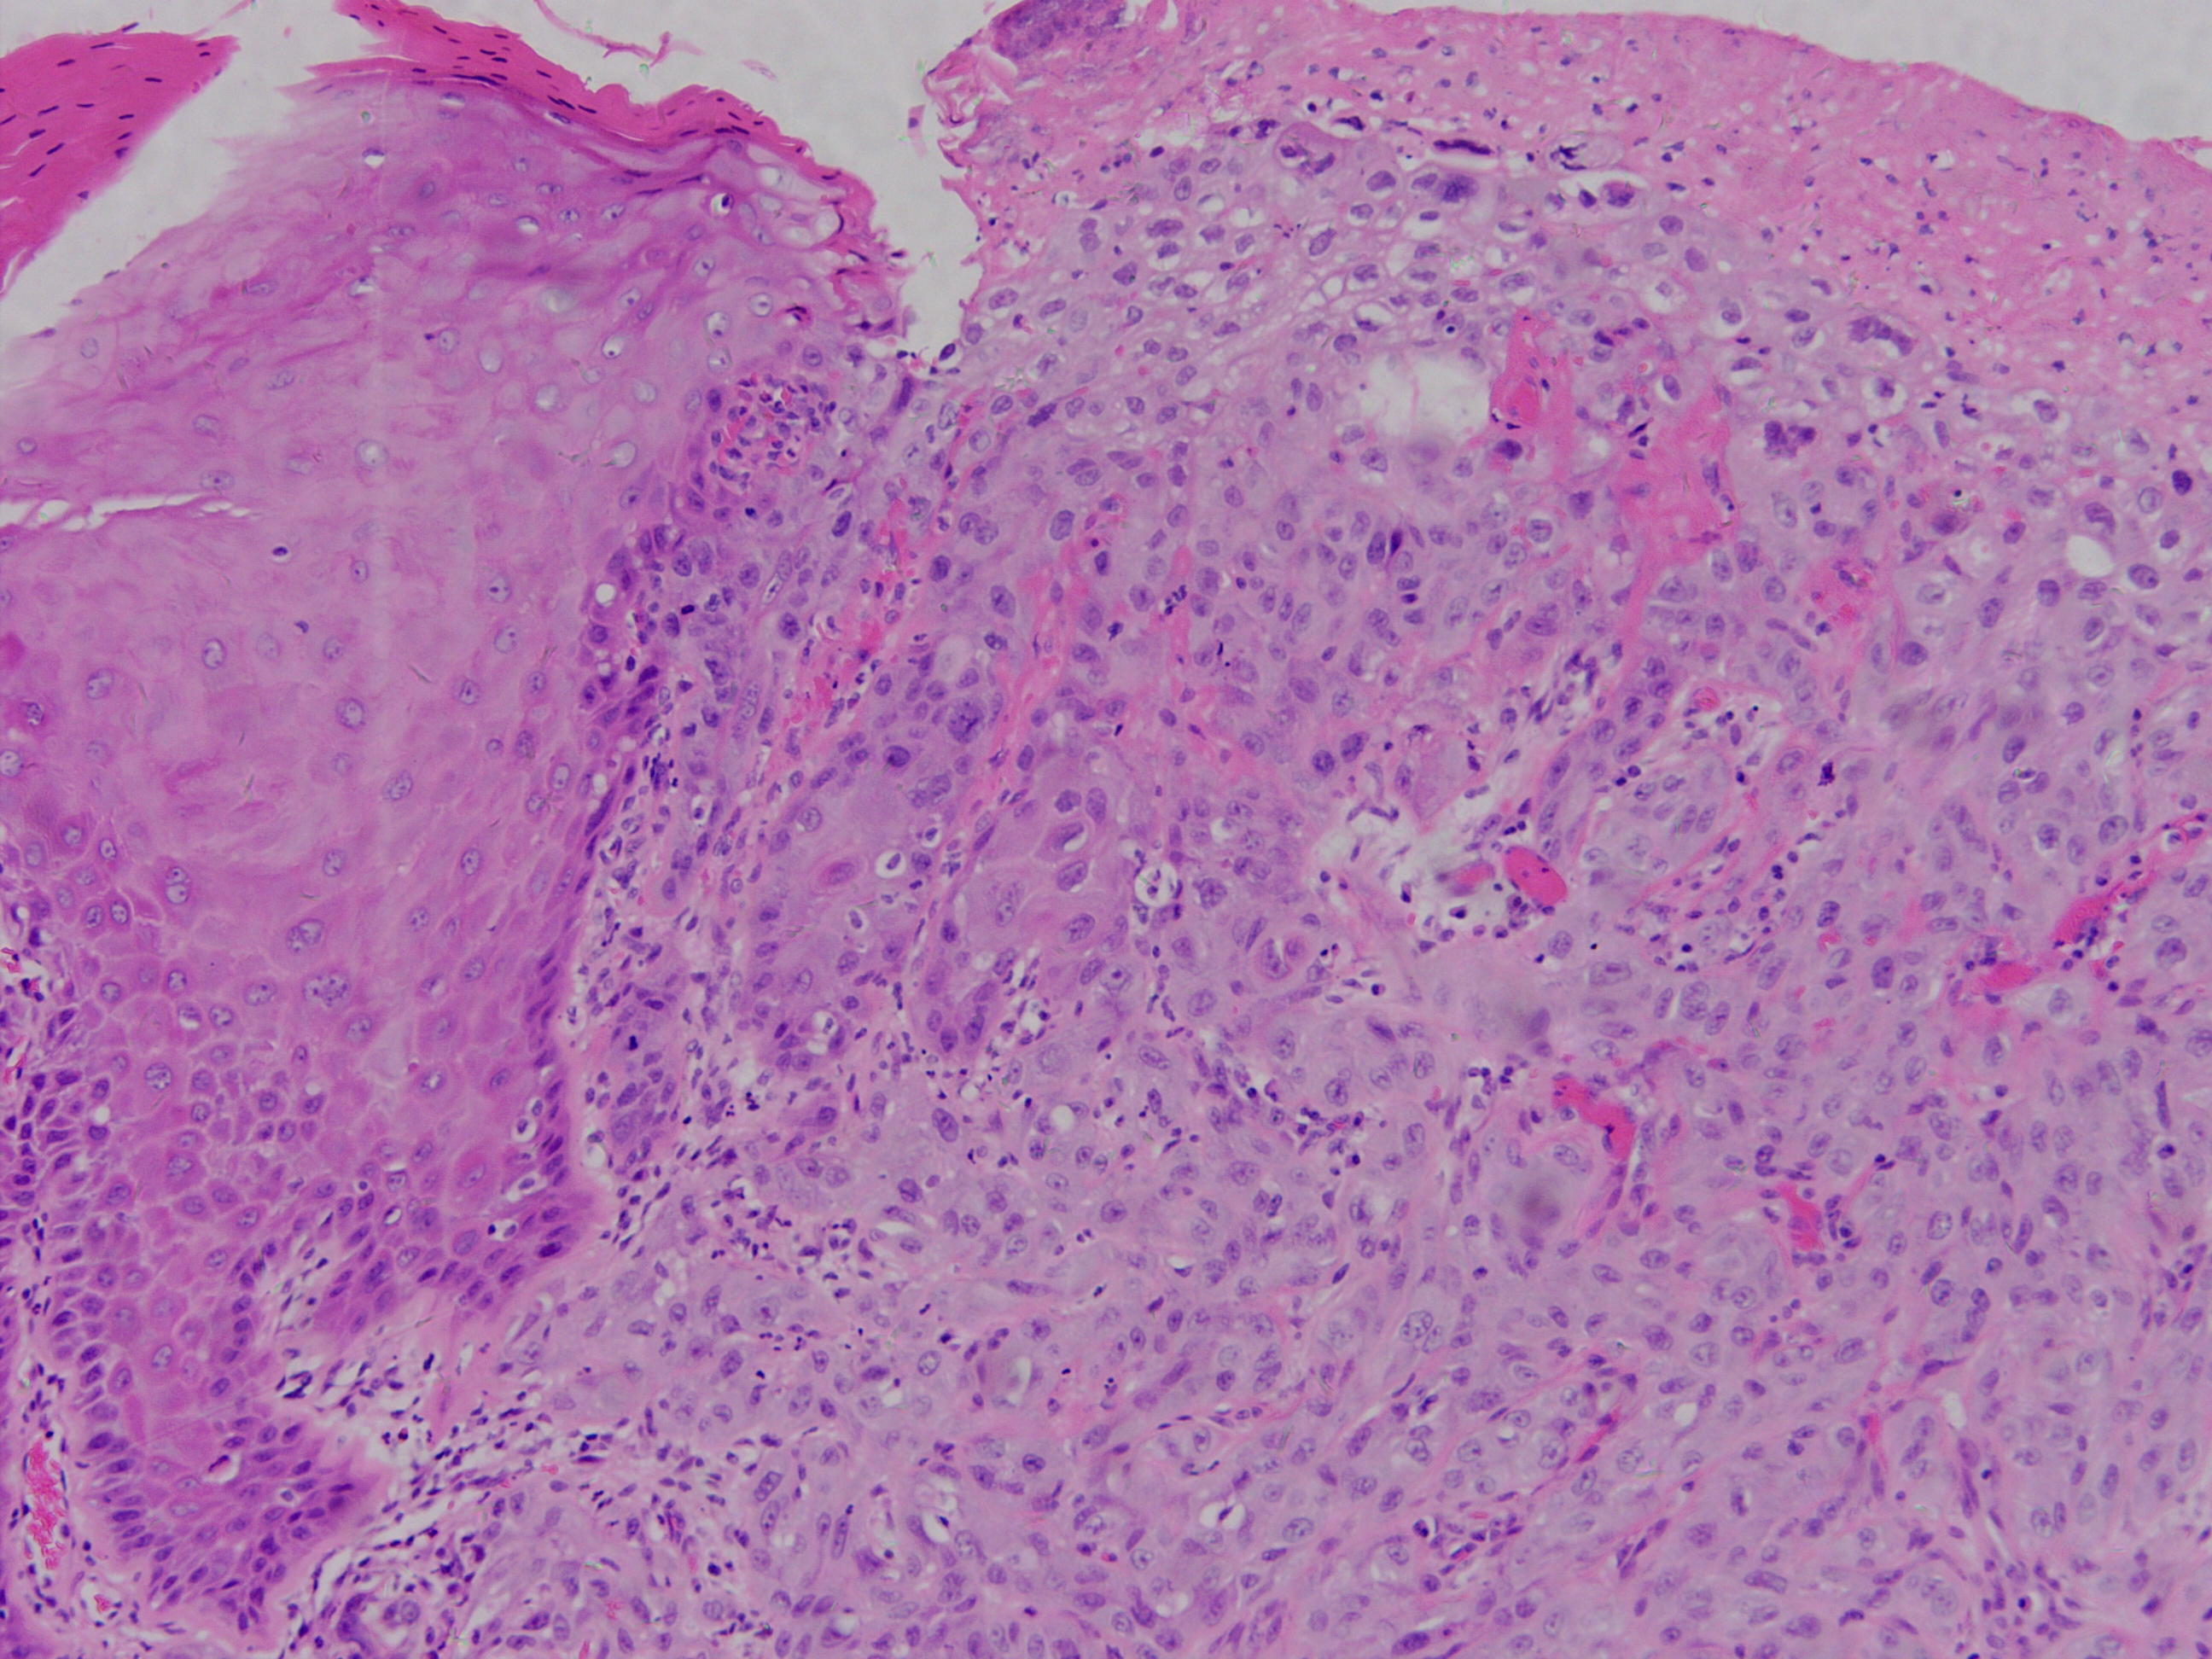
Image 1: H&E stain, 10x objective.
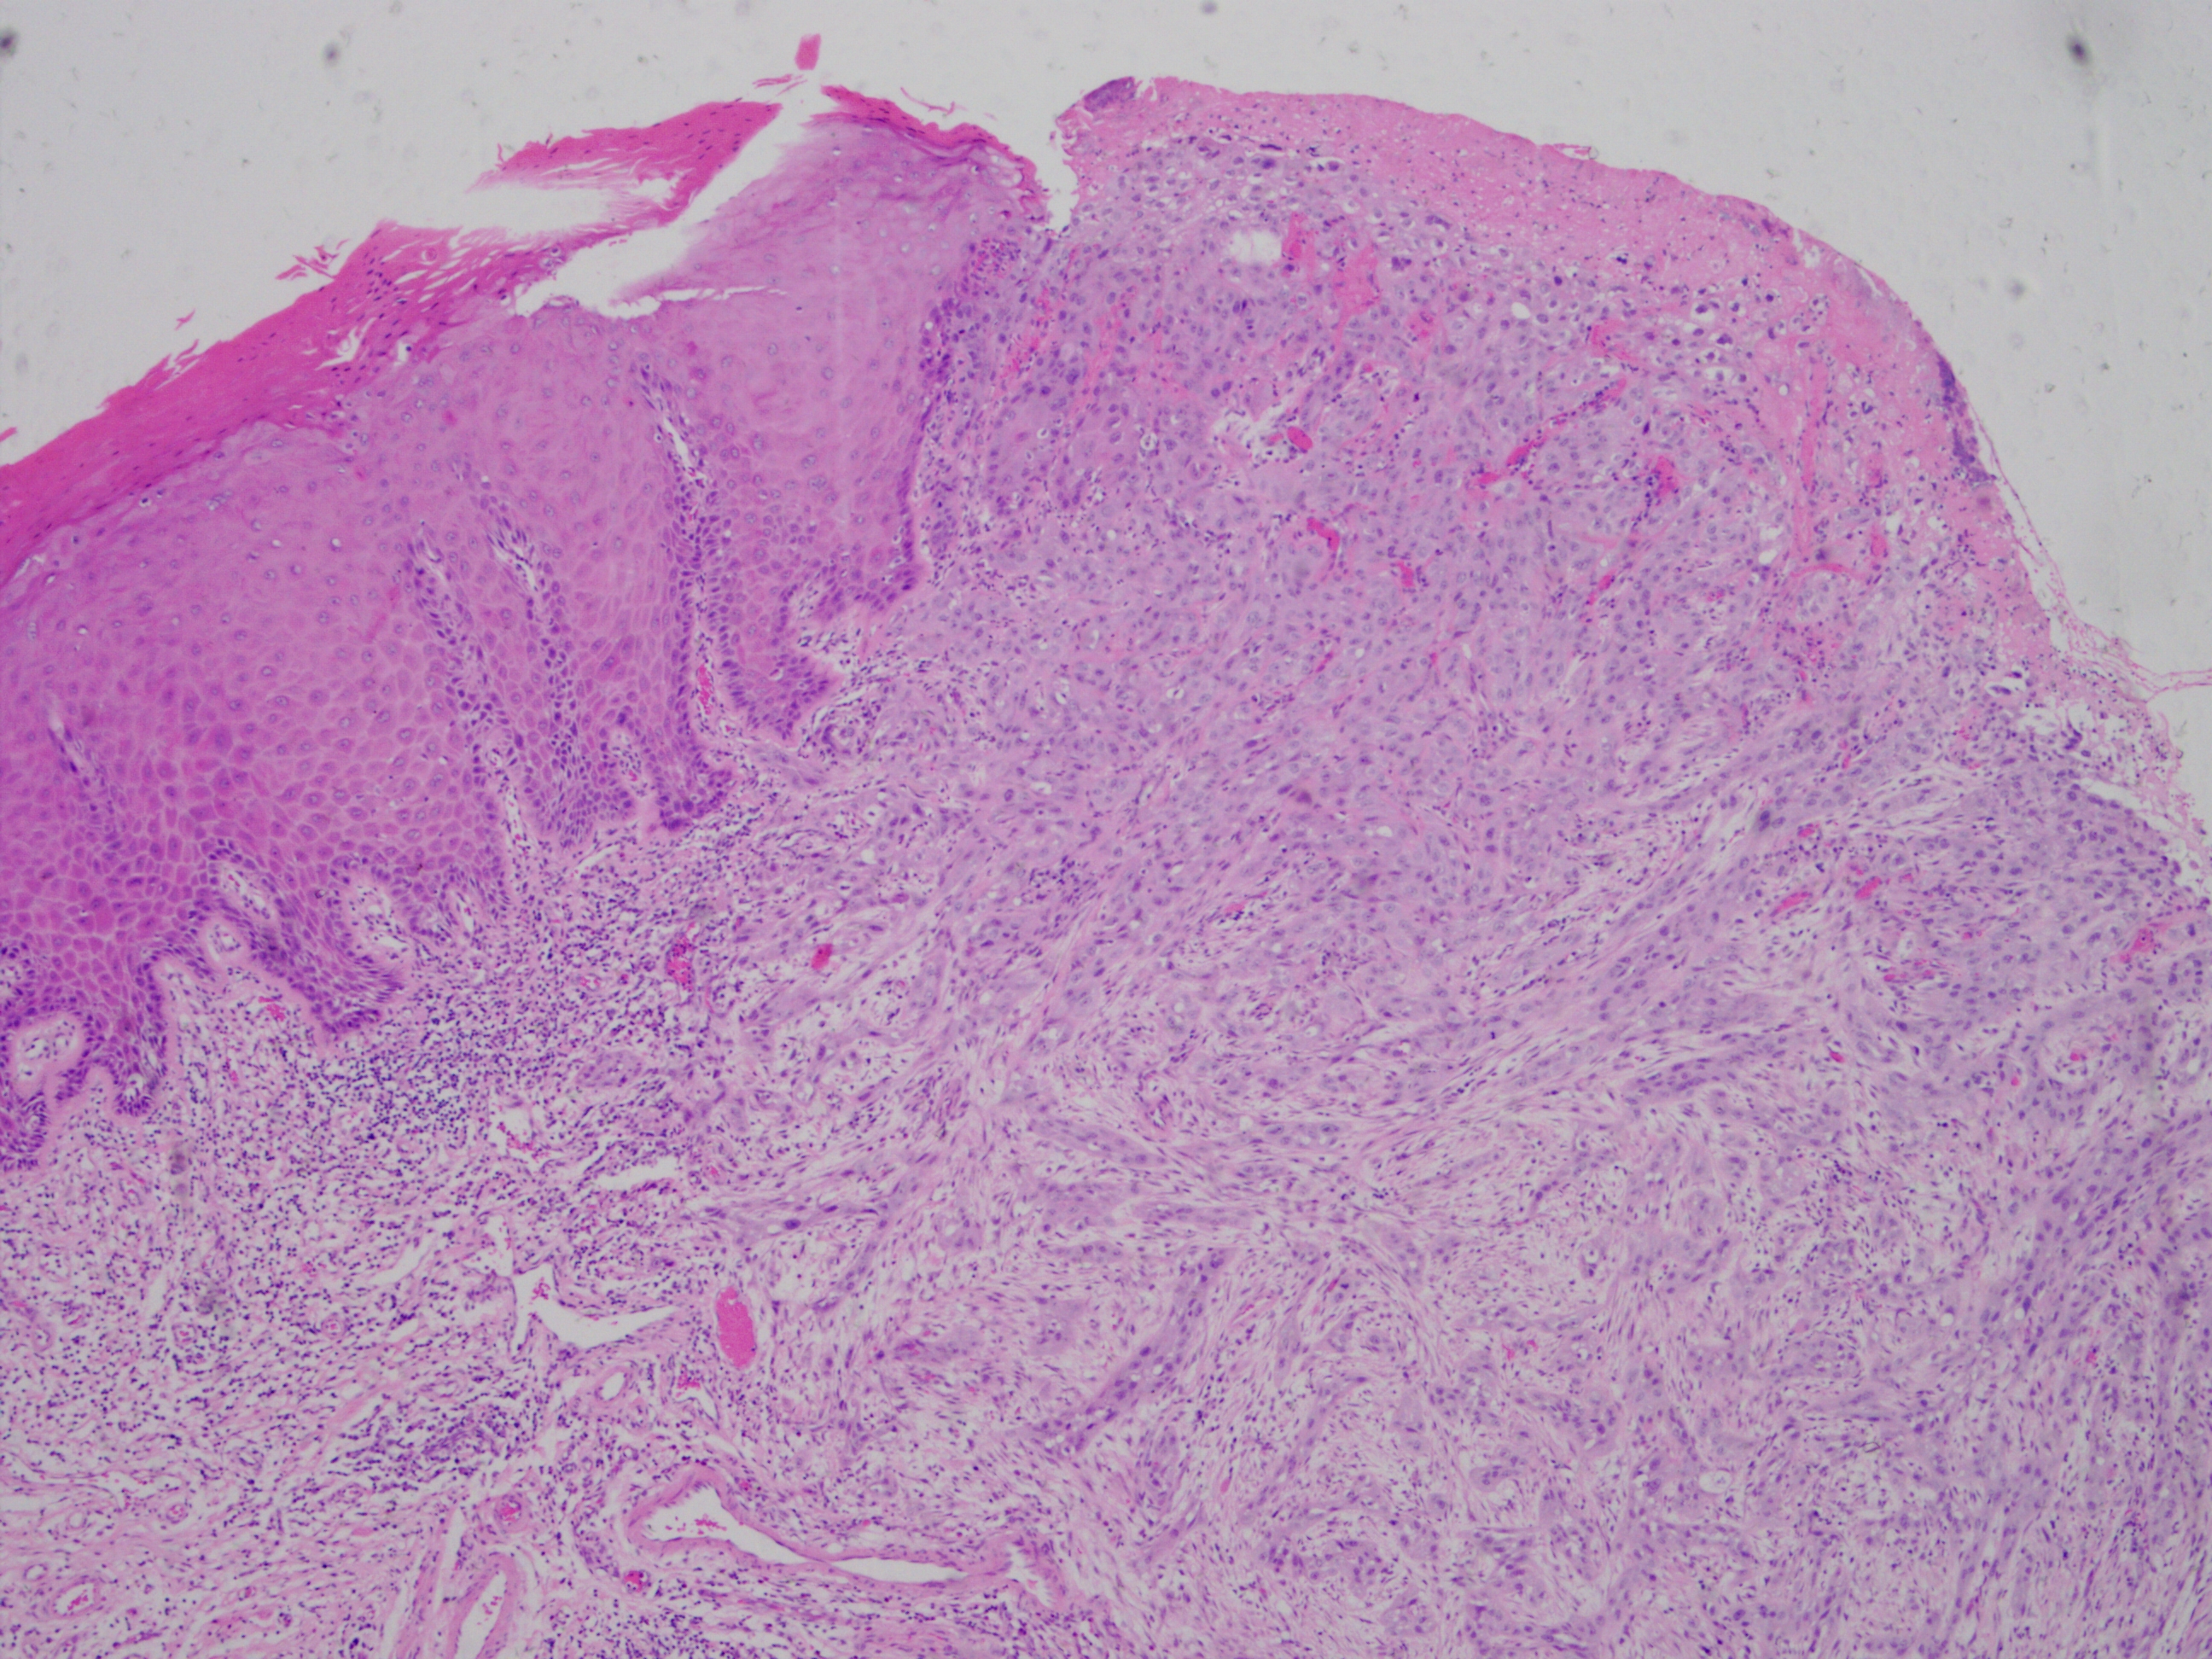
Image 2: H&E stain, 4x objective.
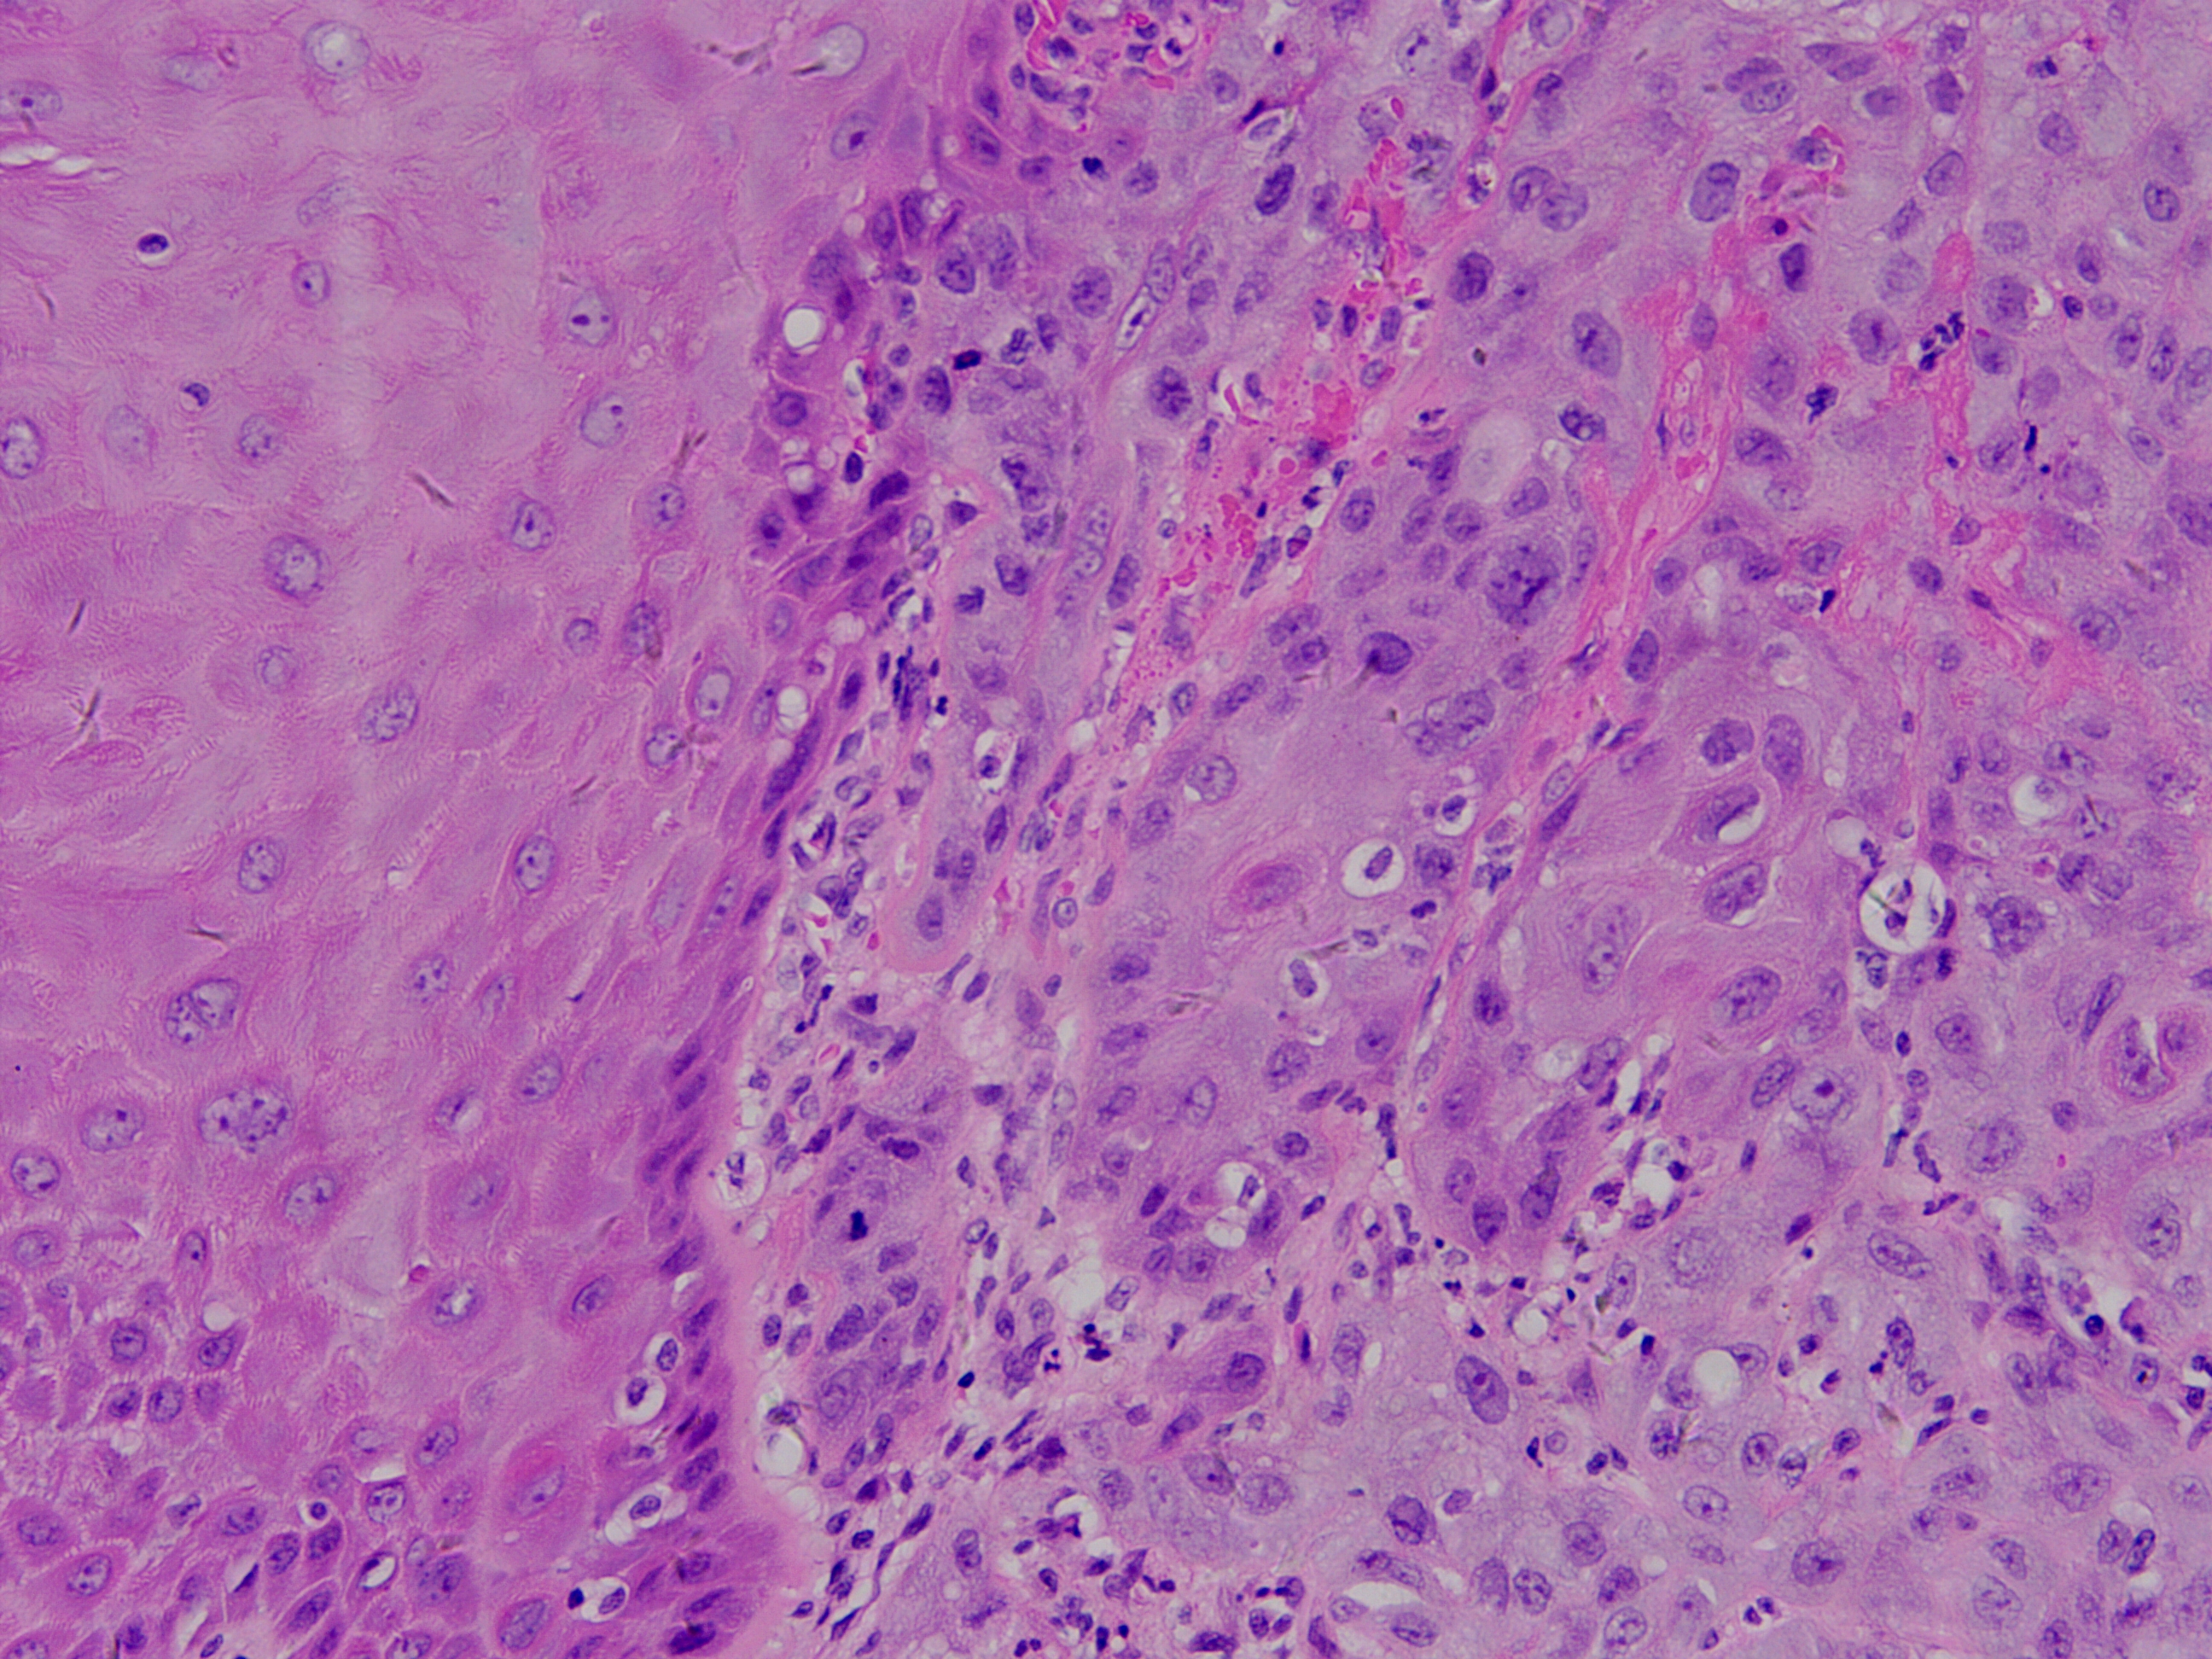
Image 3: H&E stain, 20x objective.
Histology of a lesion of the tongue (H&E). The pathologist photographed the lesion.
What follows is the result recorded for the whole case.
The patient's tumor was reported as oral squamous cell carcinoma, moderately differentiated.